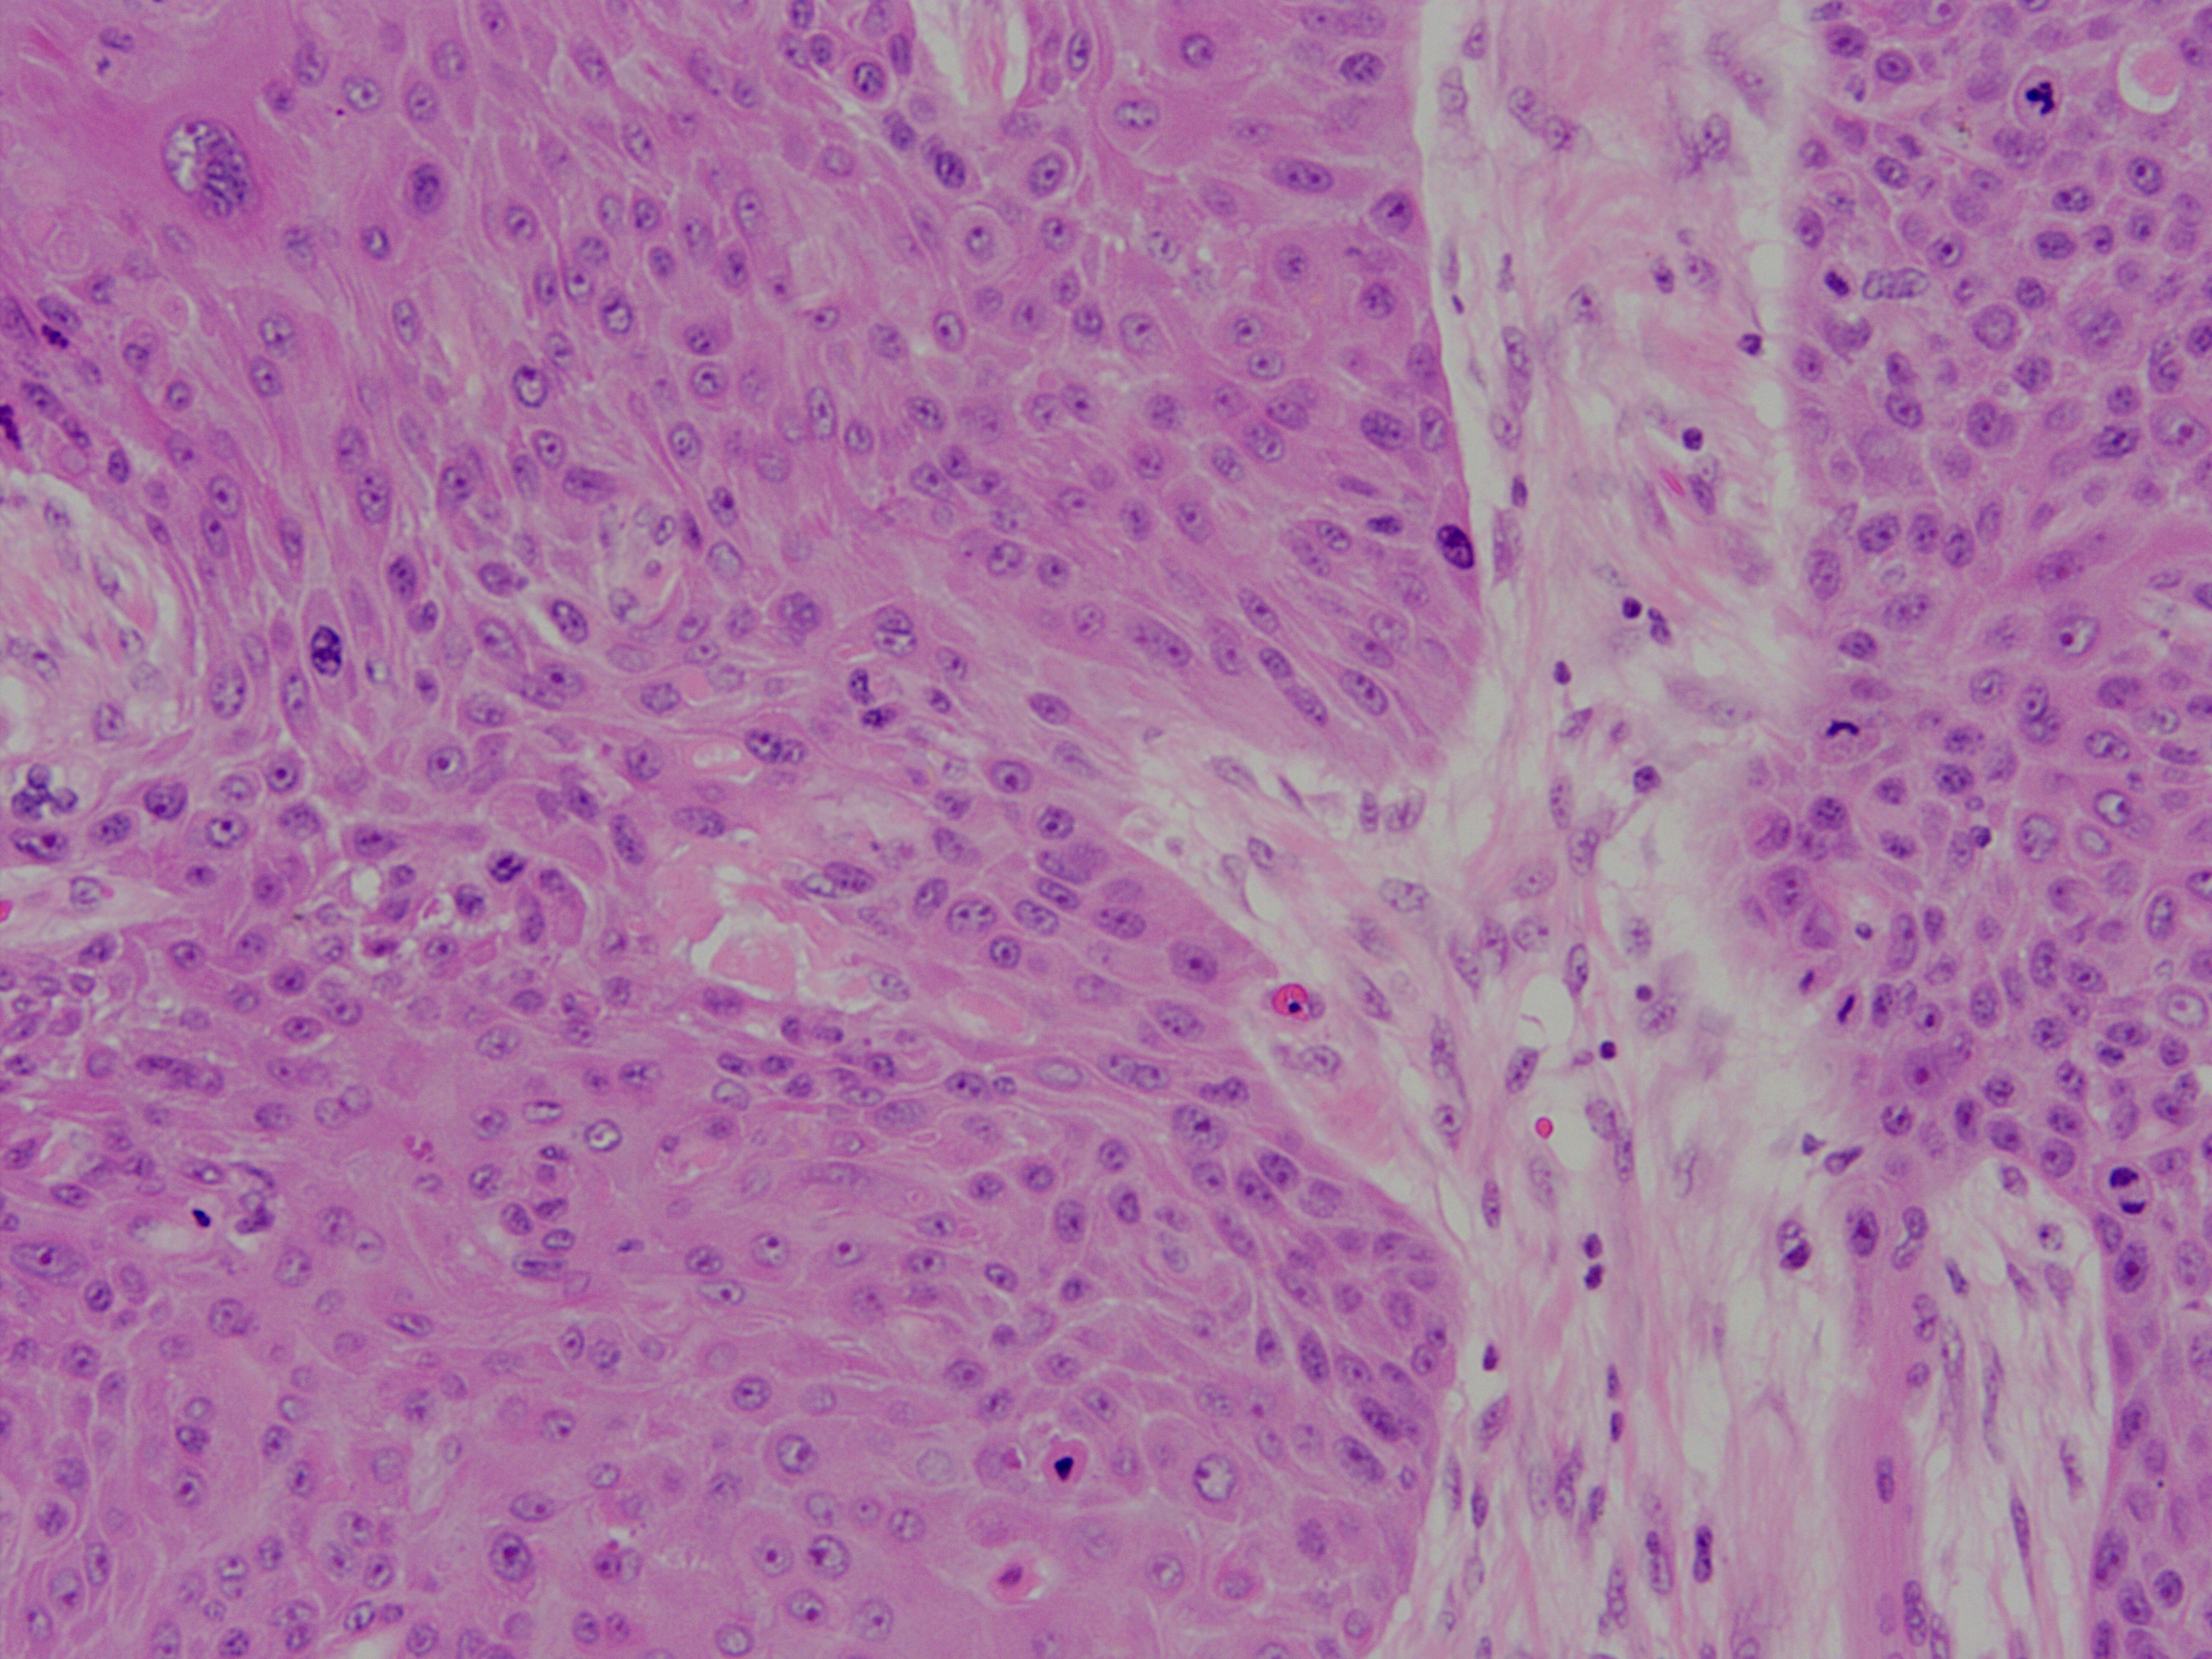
Image 1: H&E stain, 20× objective.
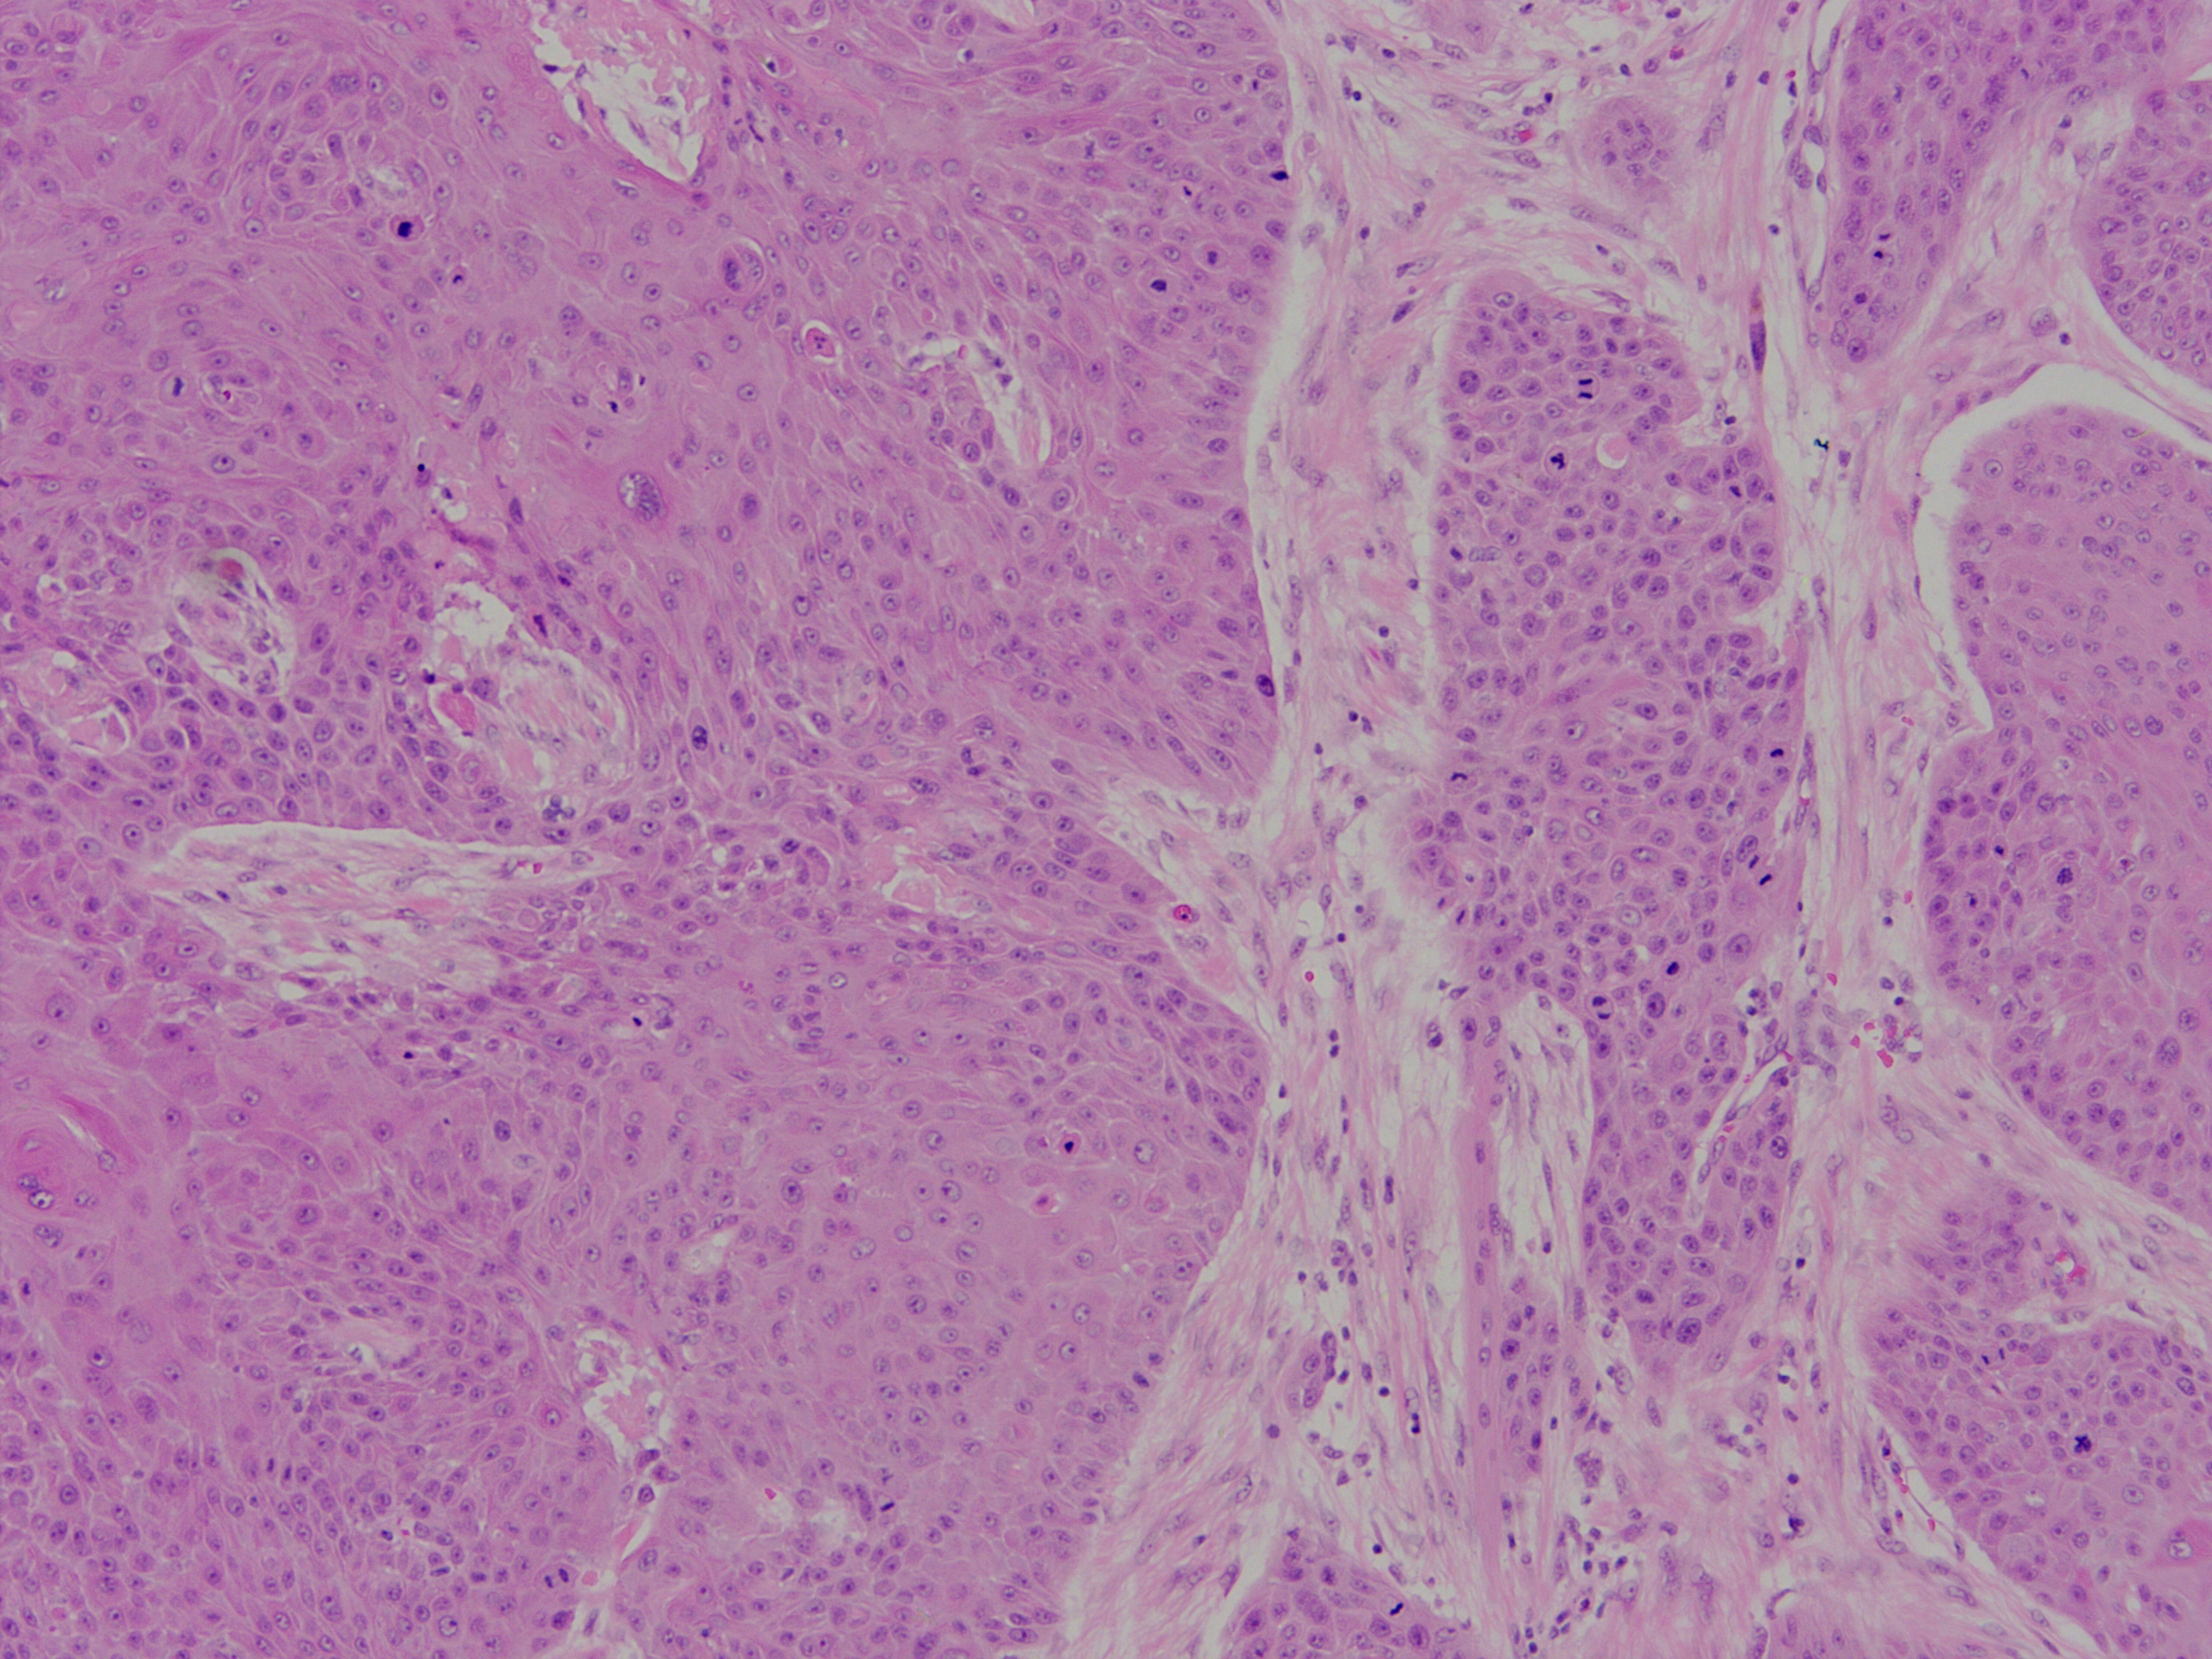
Image 2: H&E stain, 10× objective.
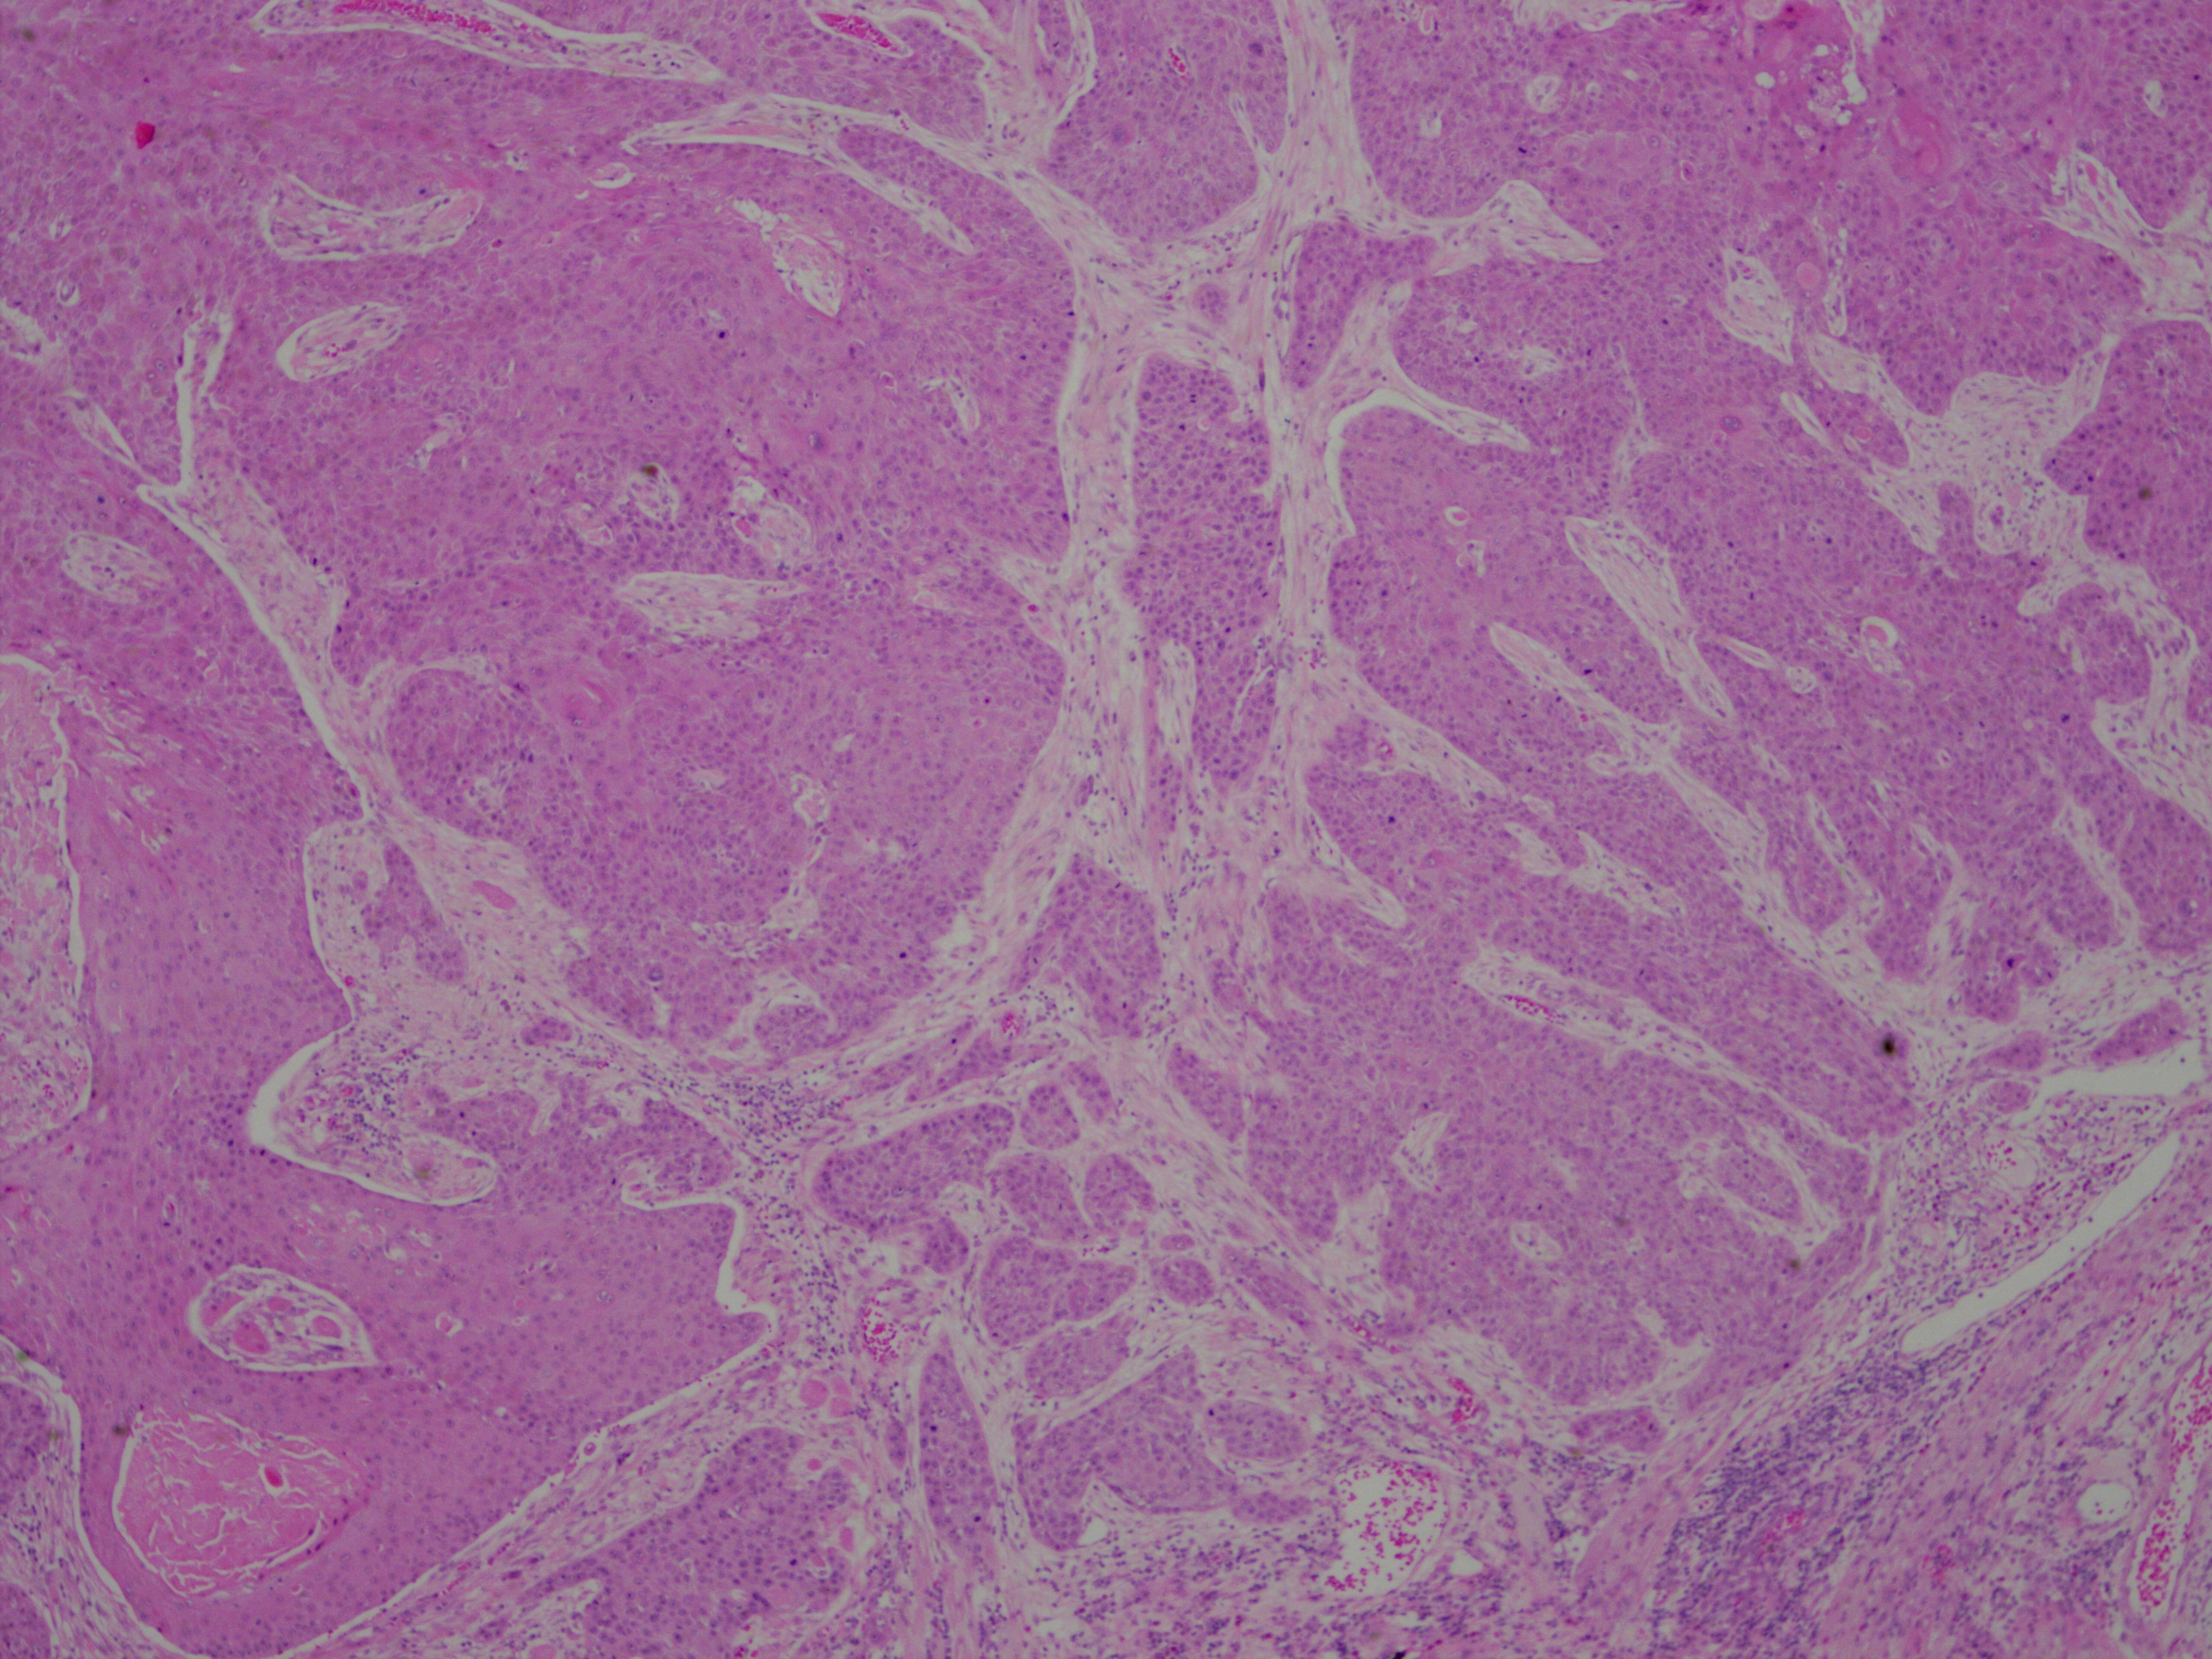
Image 3: H&E stain, 4× objective.
H&E-stained tissue from a patient who had surgery for a lesion of the tongue. The photos show the central part of the tumor.
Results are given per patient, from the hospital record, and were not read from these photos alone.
The patient's tumor was reported as moderately differentiated squamous cell carcinoma (G2). The record notes lymph node metastasis. The record does not list perineural invasion or vascular invasion. The record gives the resection margin as negative.